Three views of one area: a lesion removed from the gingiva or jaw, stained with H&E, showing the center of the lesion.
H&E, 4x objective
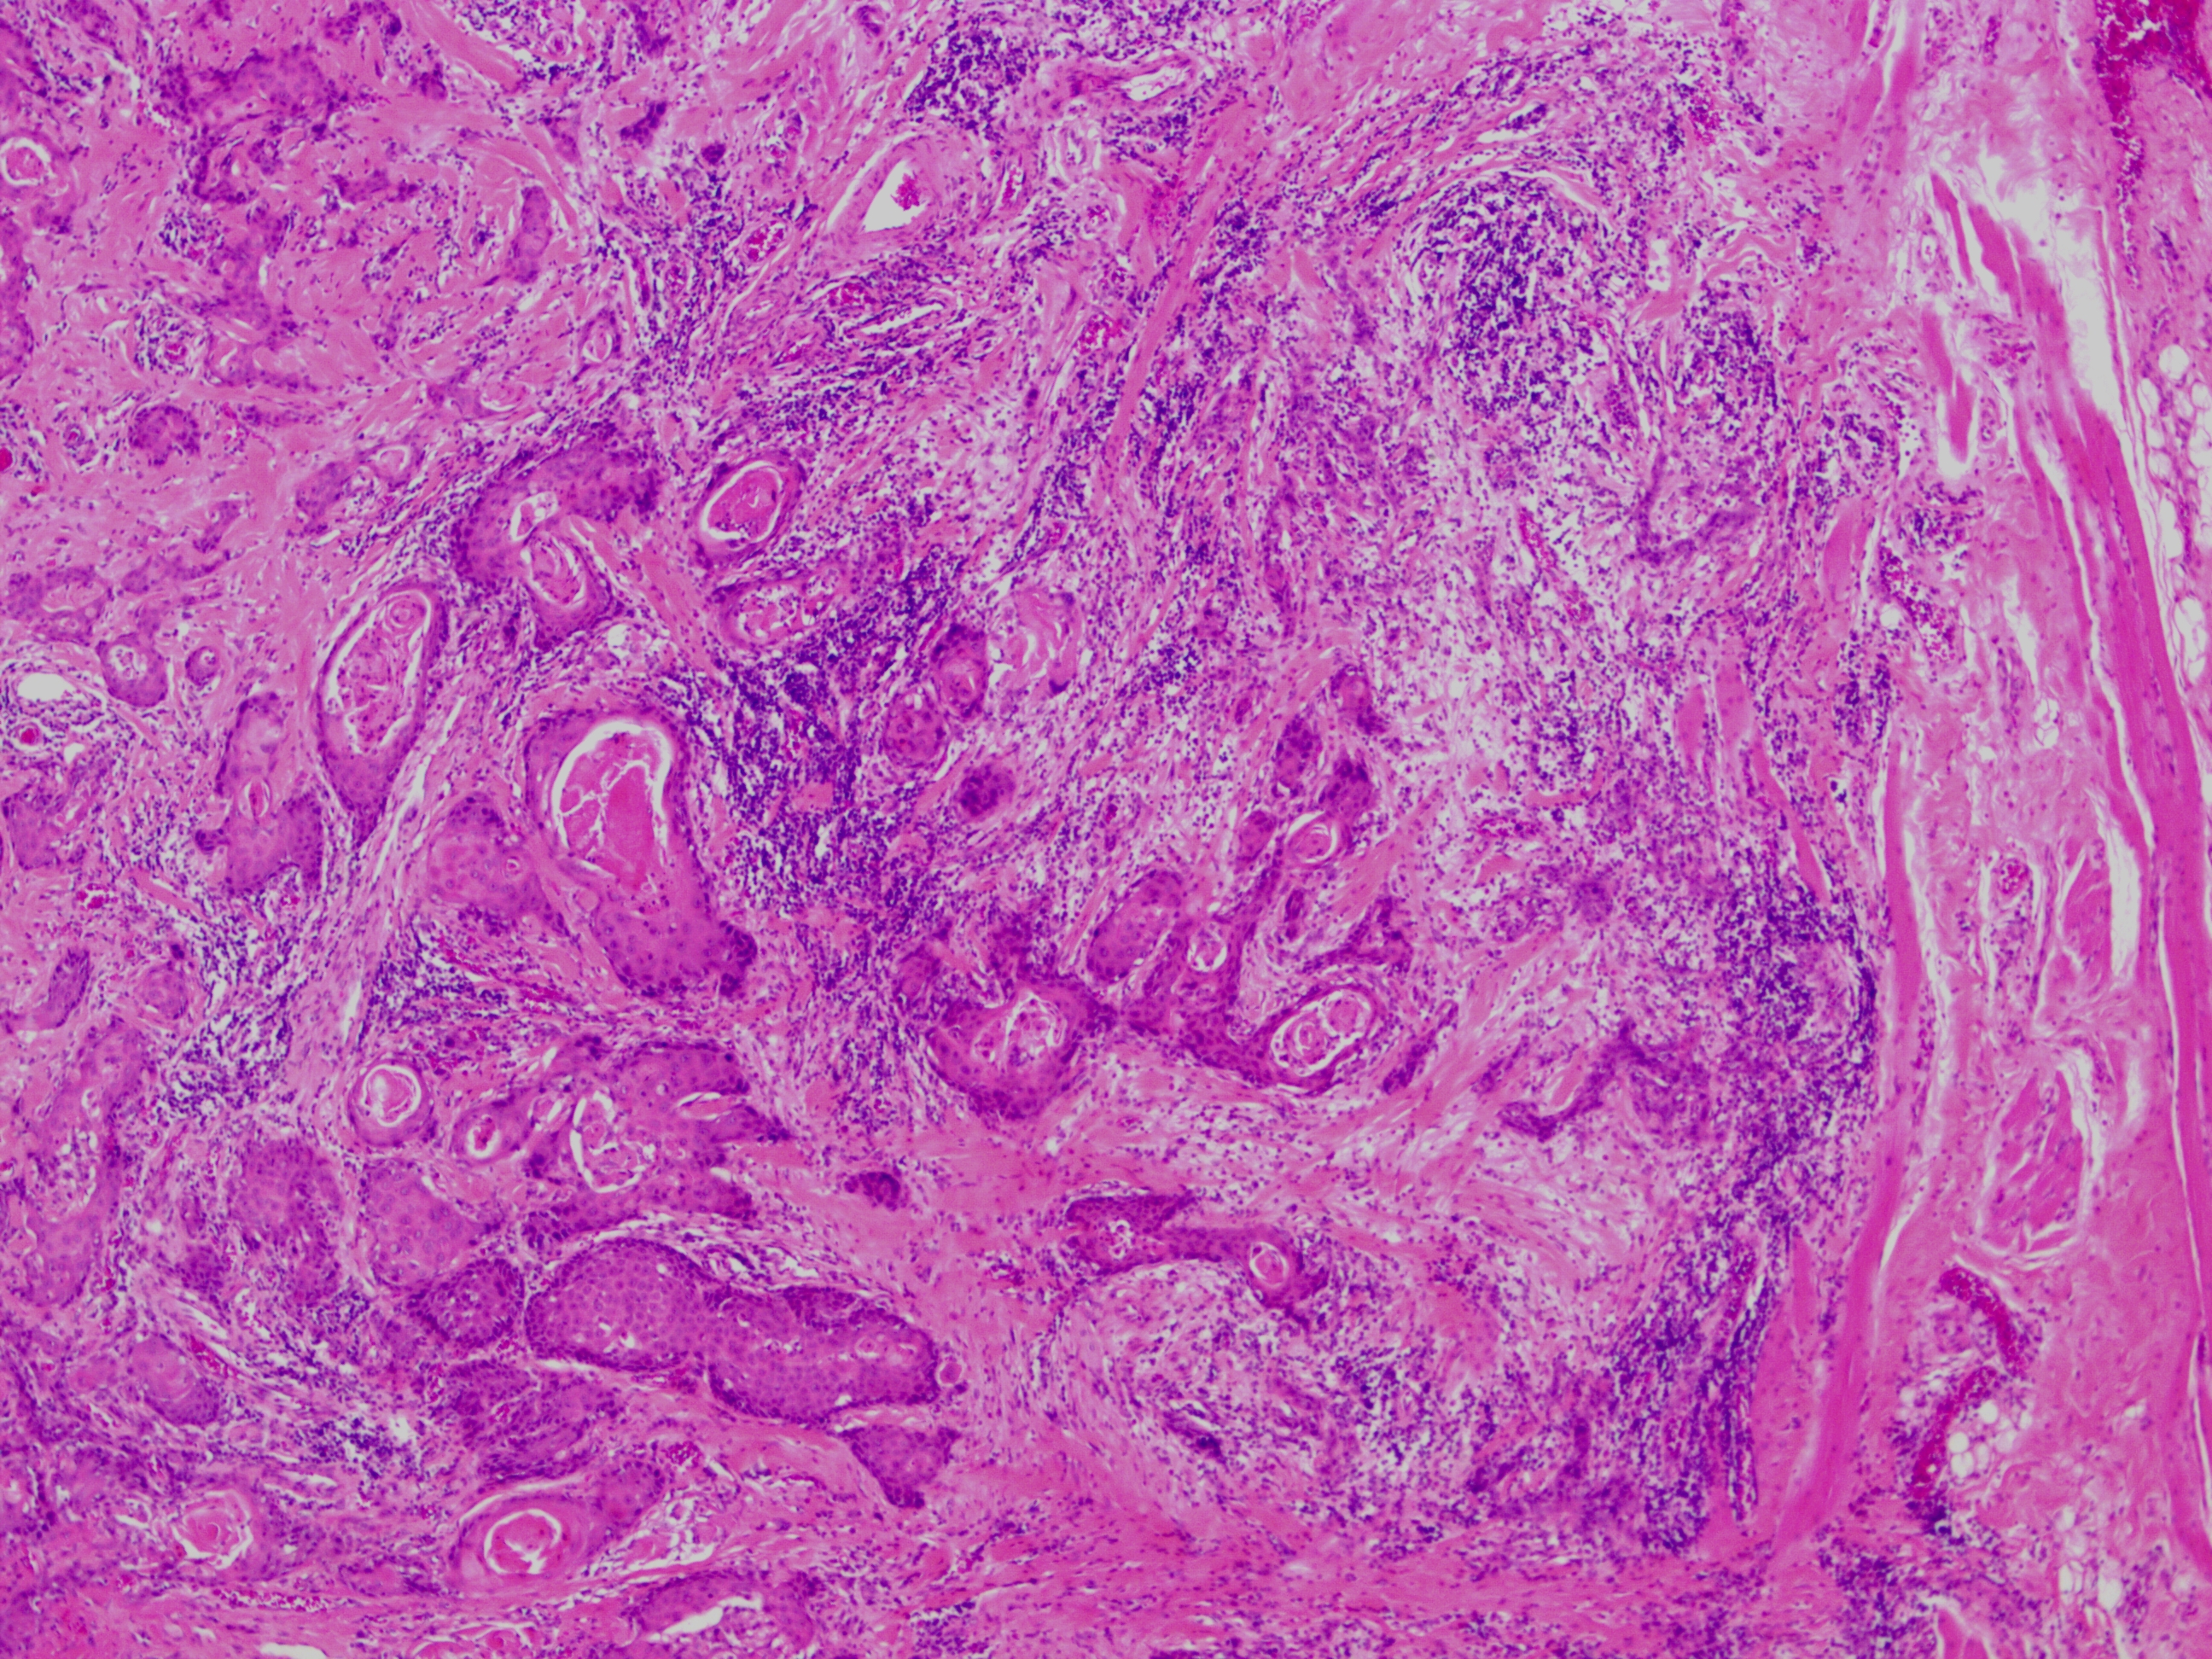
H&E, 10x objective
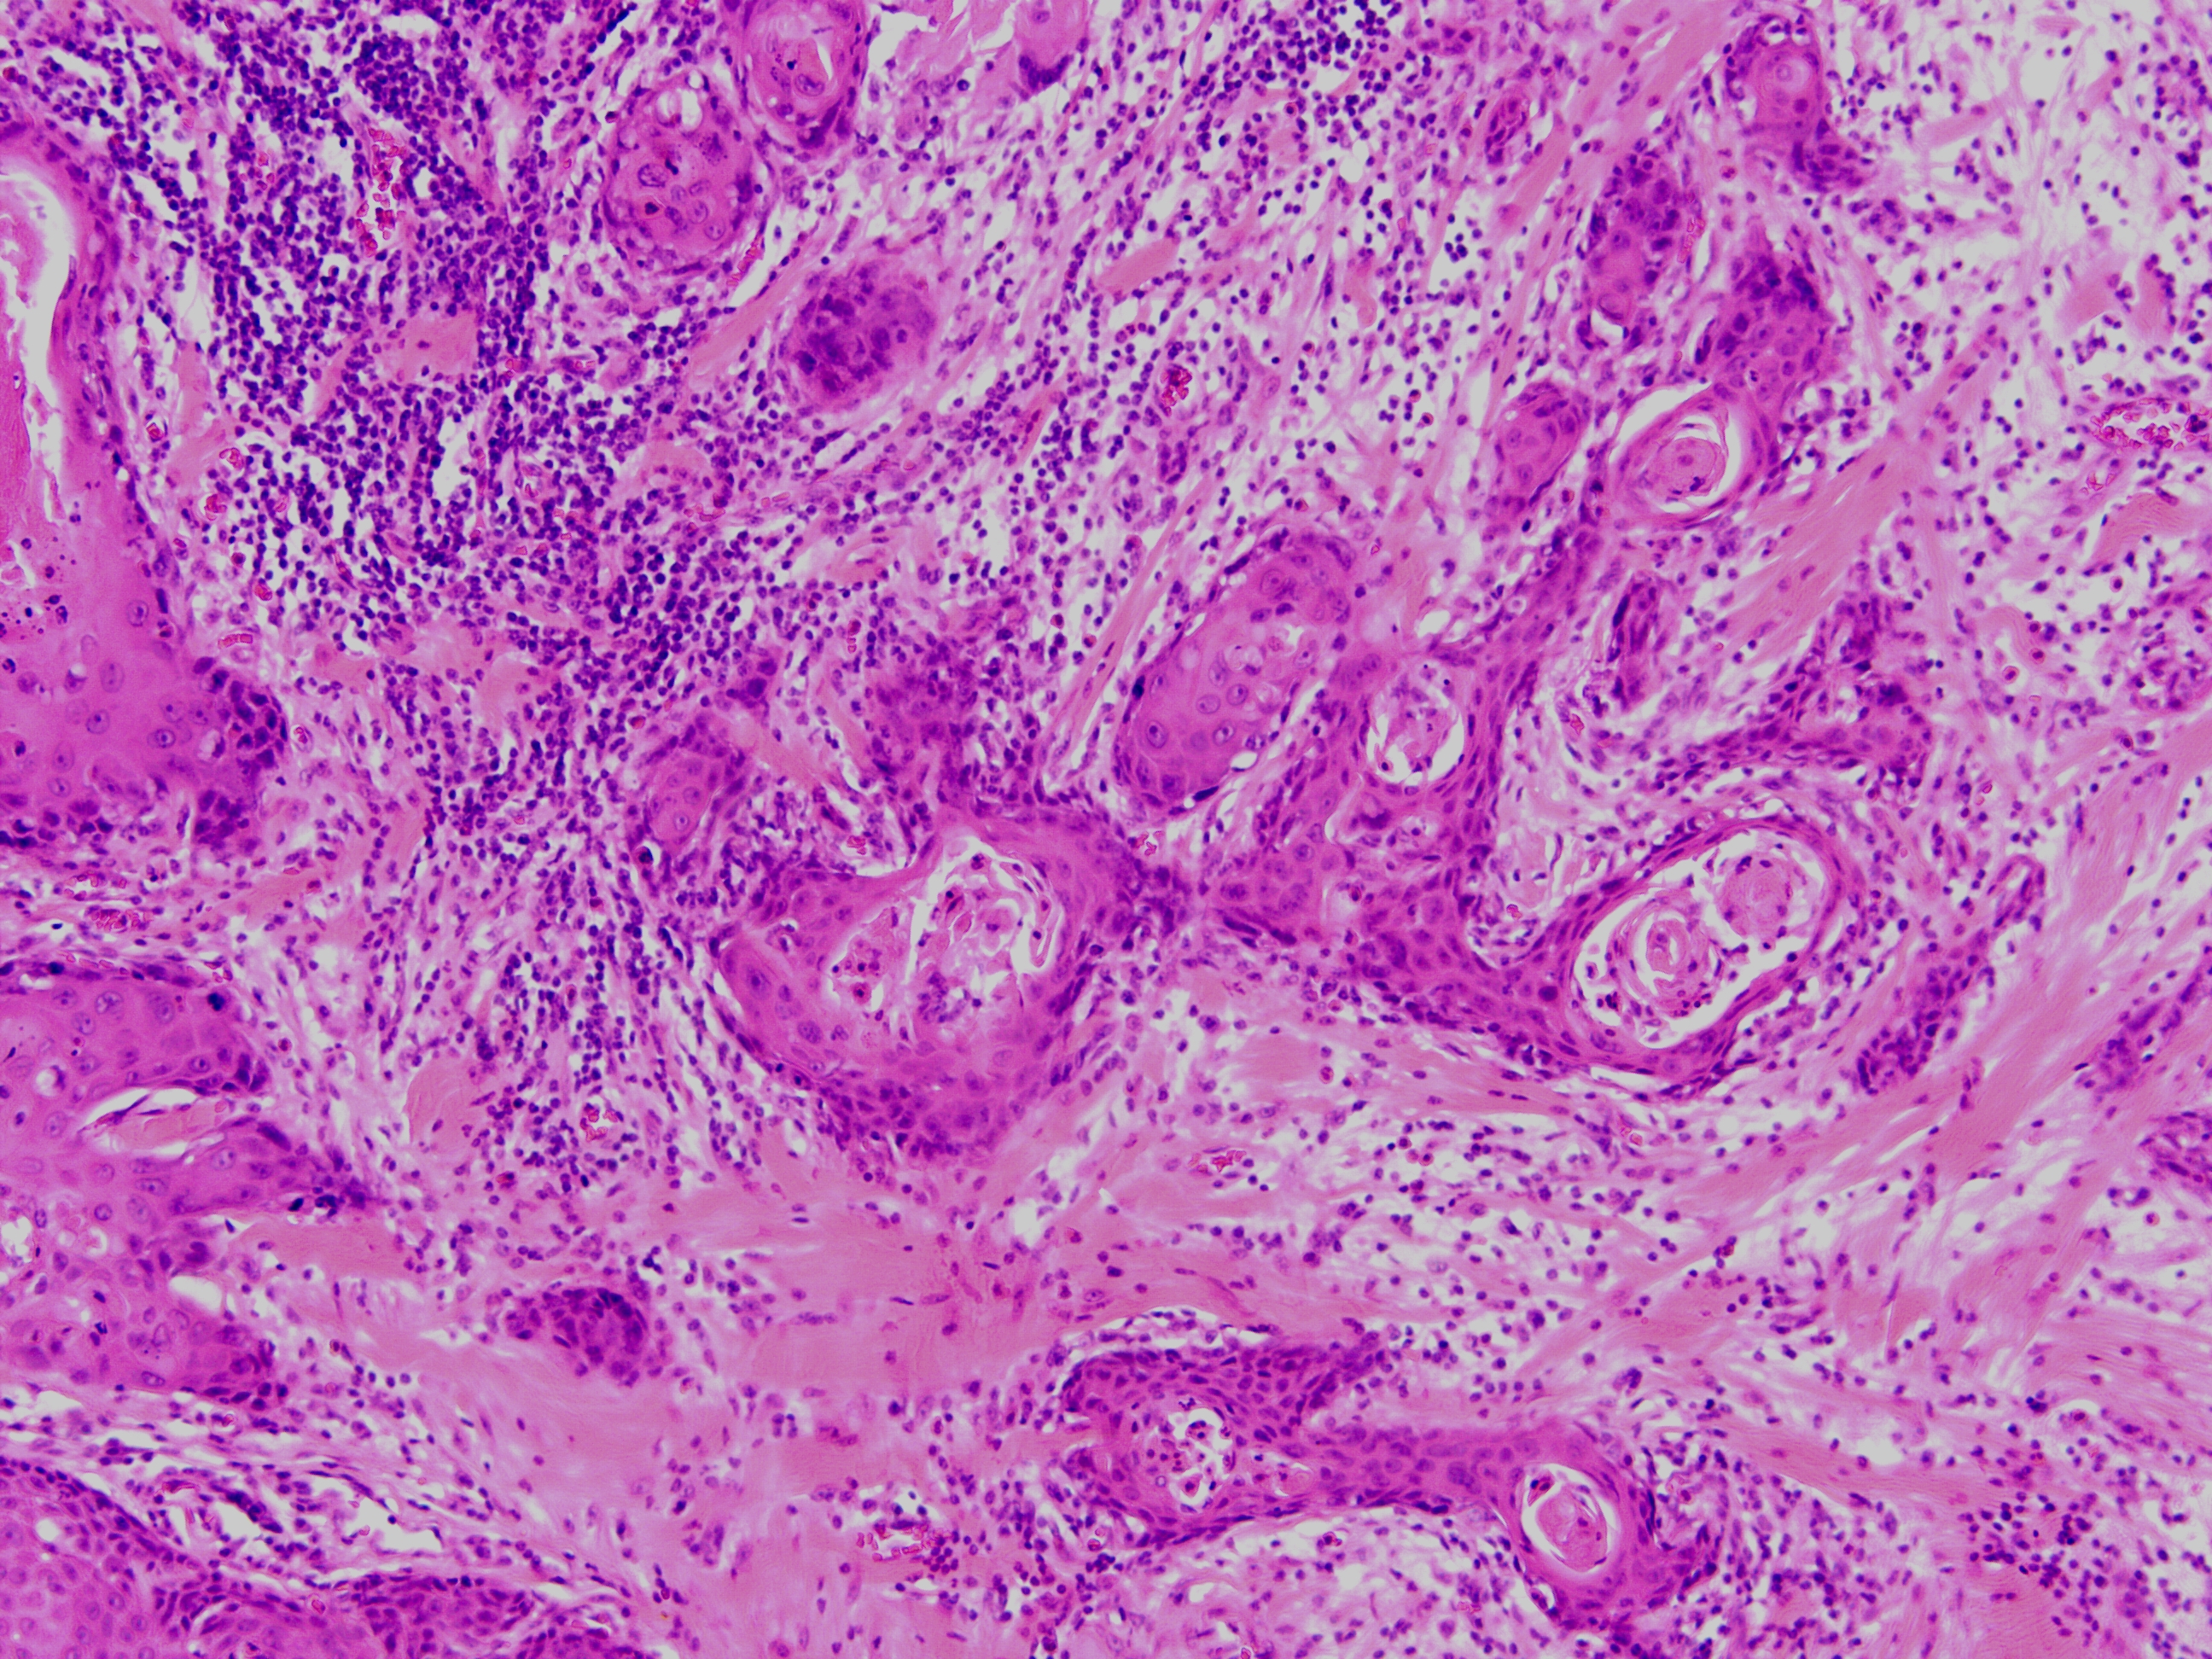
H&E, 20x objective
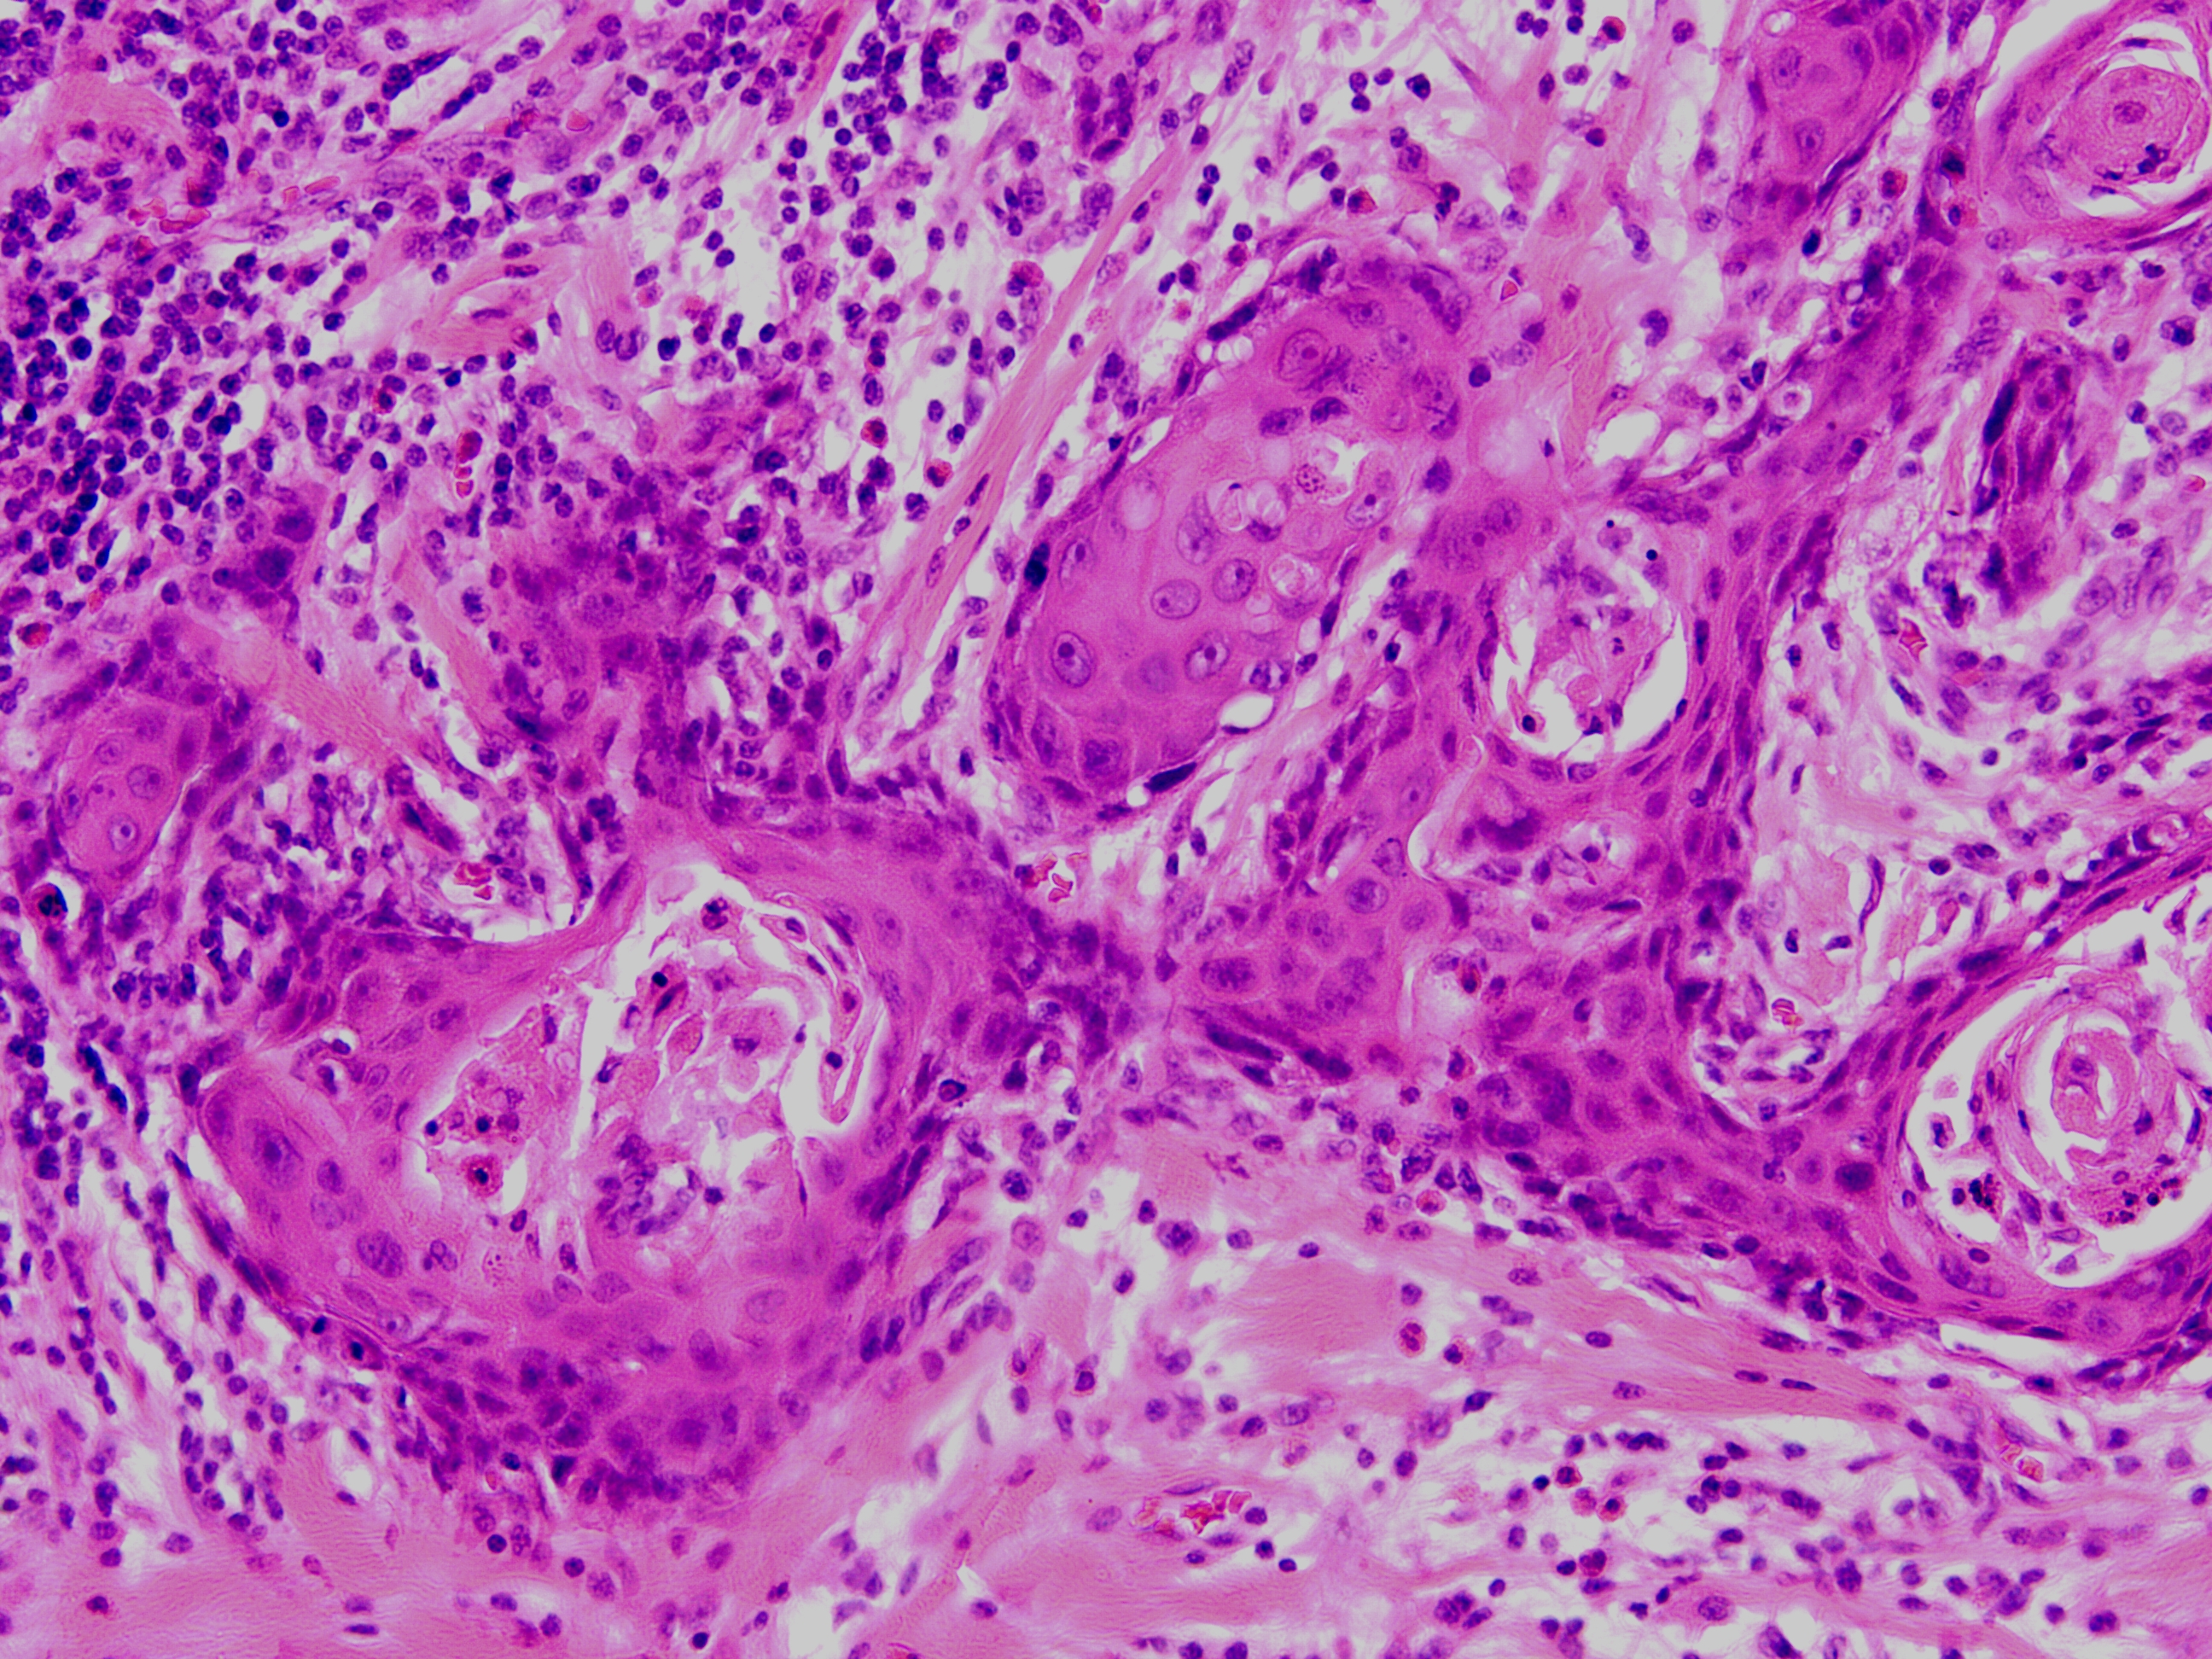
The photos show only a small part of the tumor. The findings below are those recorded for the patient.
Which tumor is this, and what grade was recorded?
Squamous cell carcinoma (SCC), moderately differentiated.
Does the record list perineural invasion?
No, none was recorded.
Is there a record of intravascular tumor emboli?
No, none was recorded.
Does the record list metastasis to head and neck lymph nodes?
Yes, this was recorded.
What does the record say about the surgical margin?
Clear of tumor.